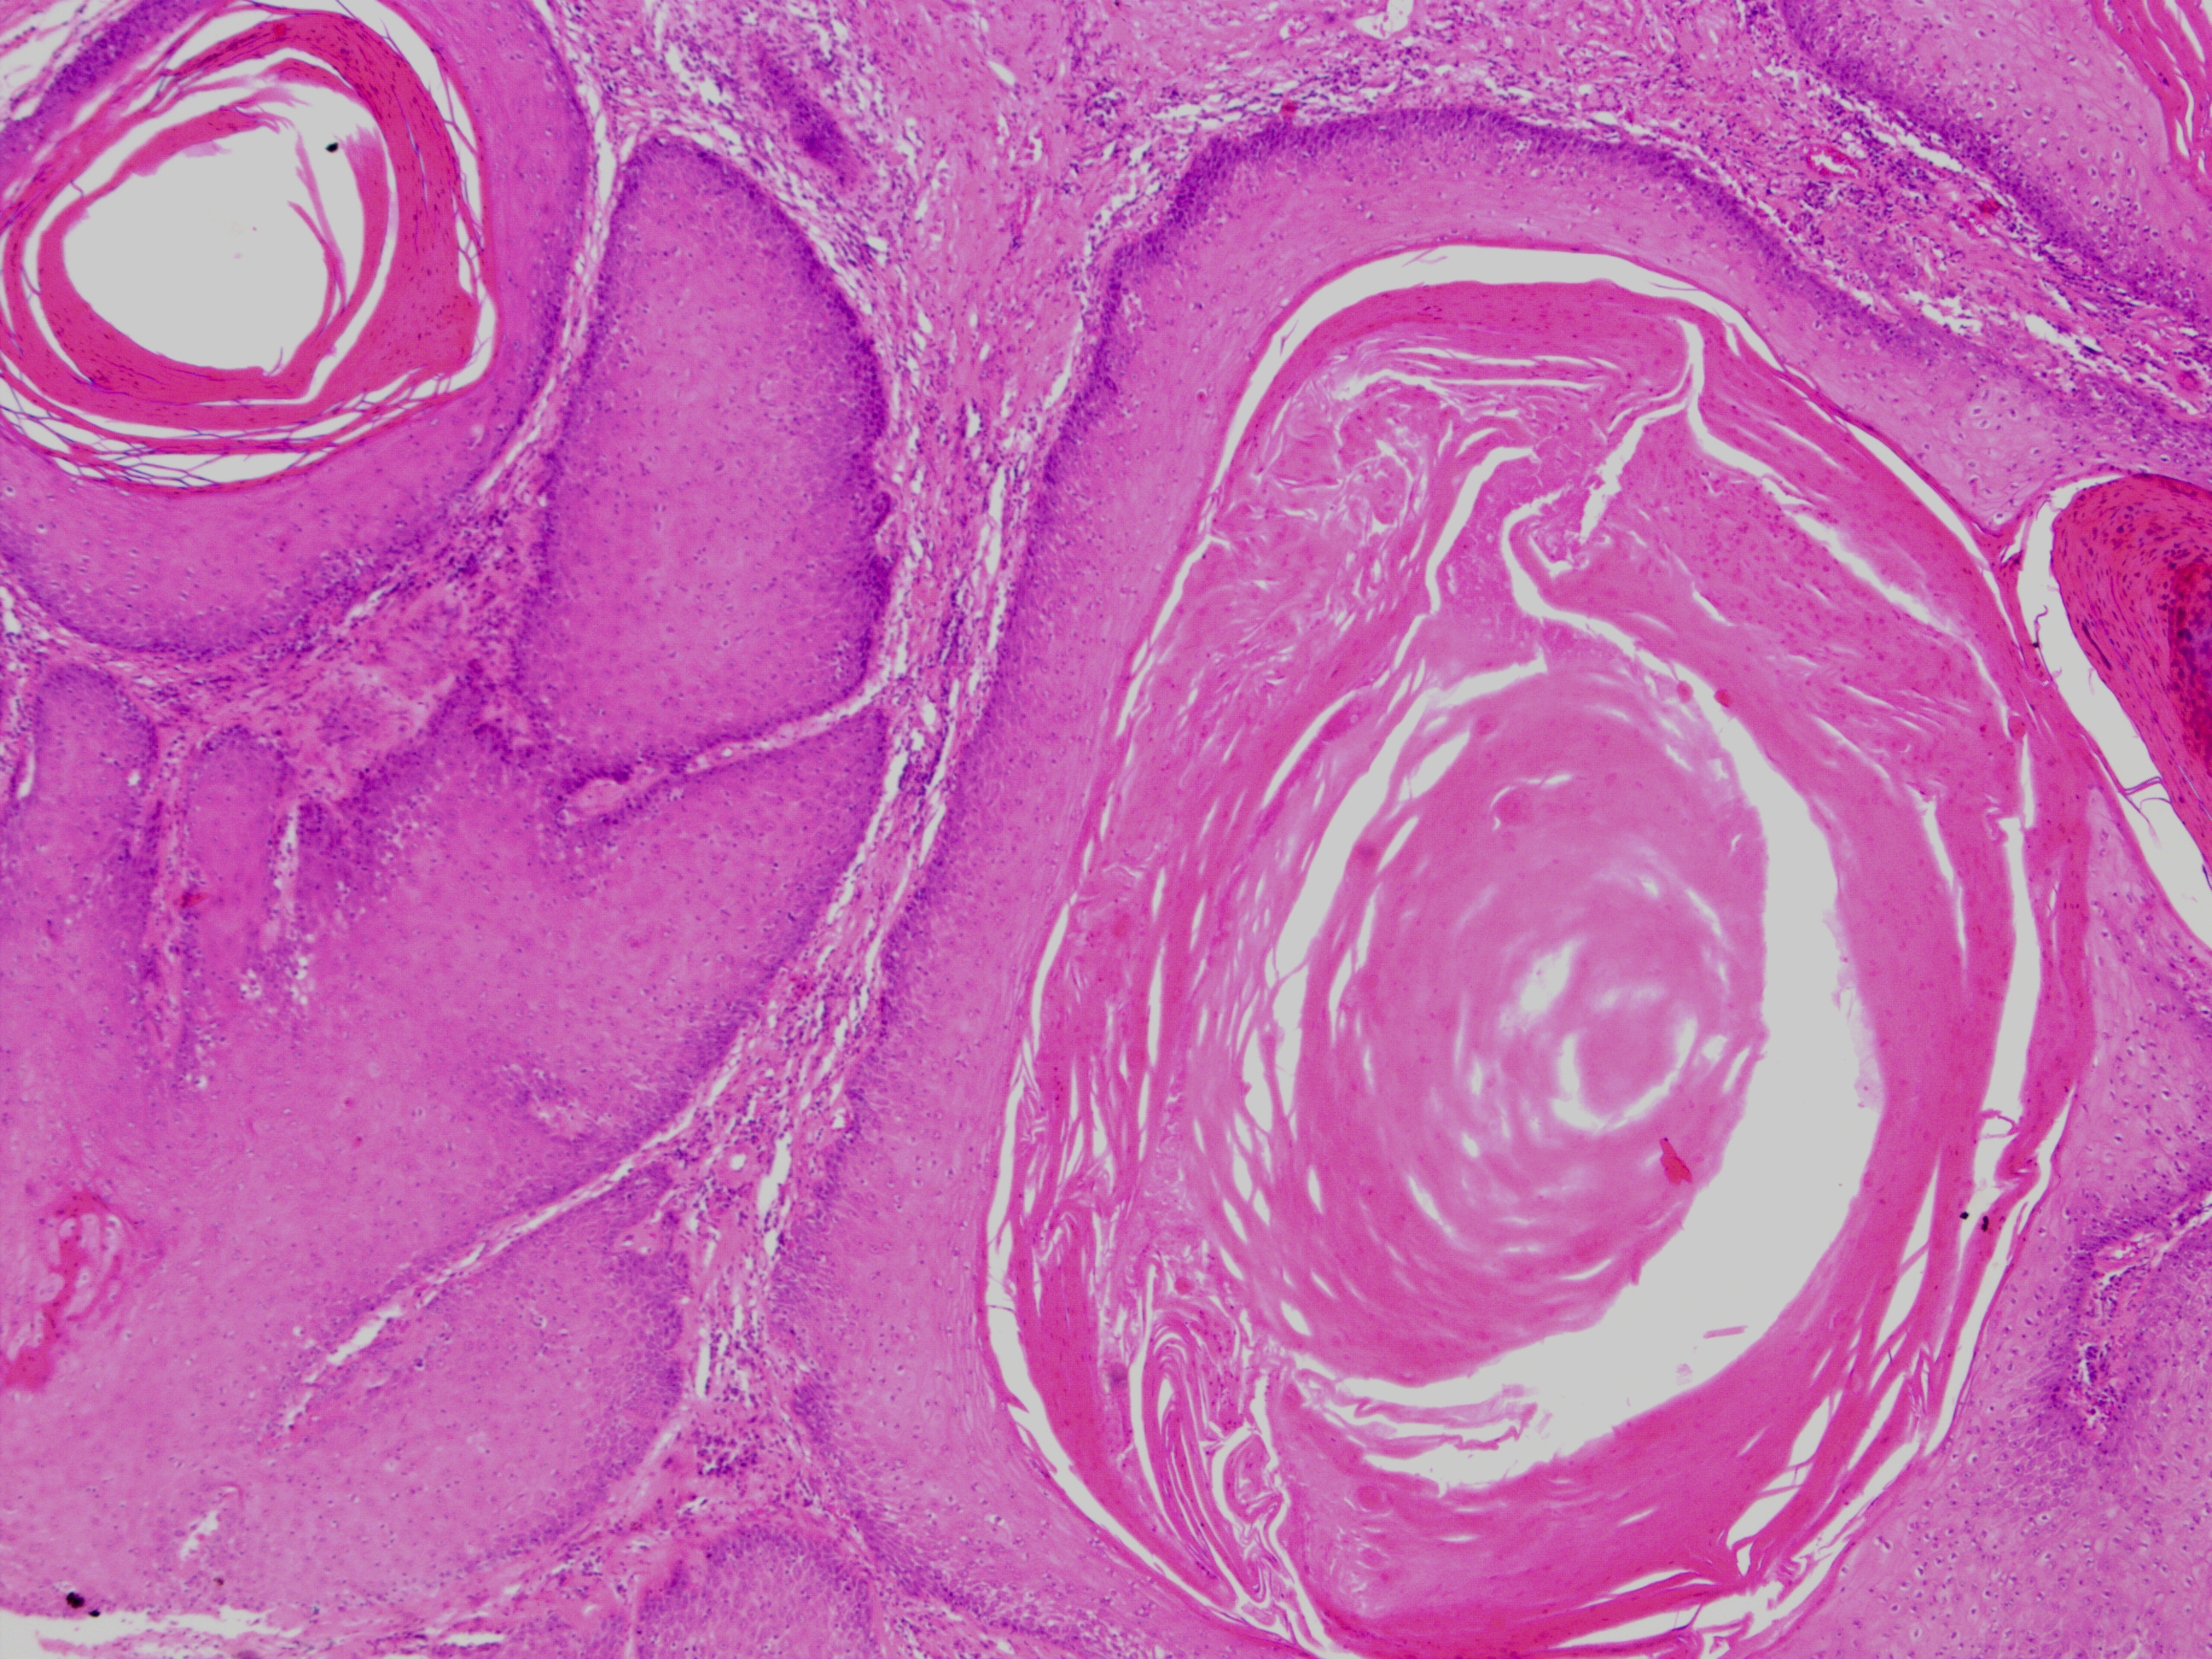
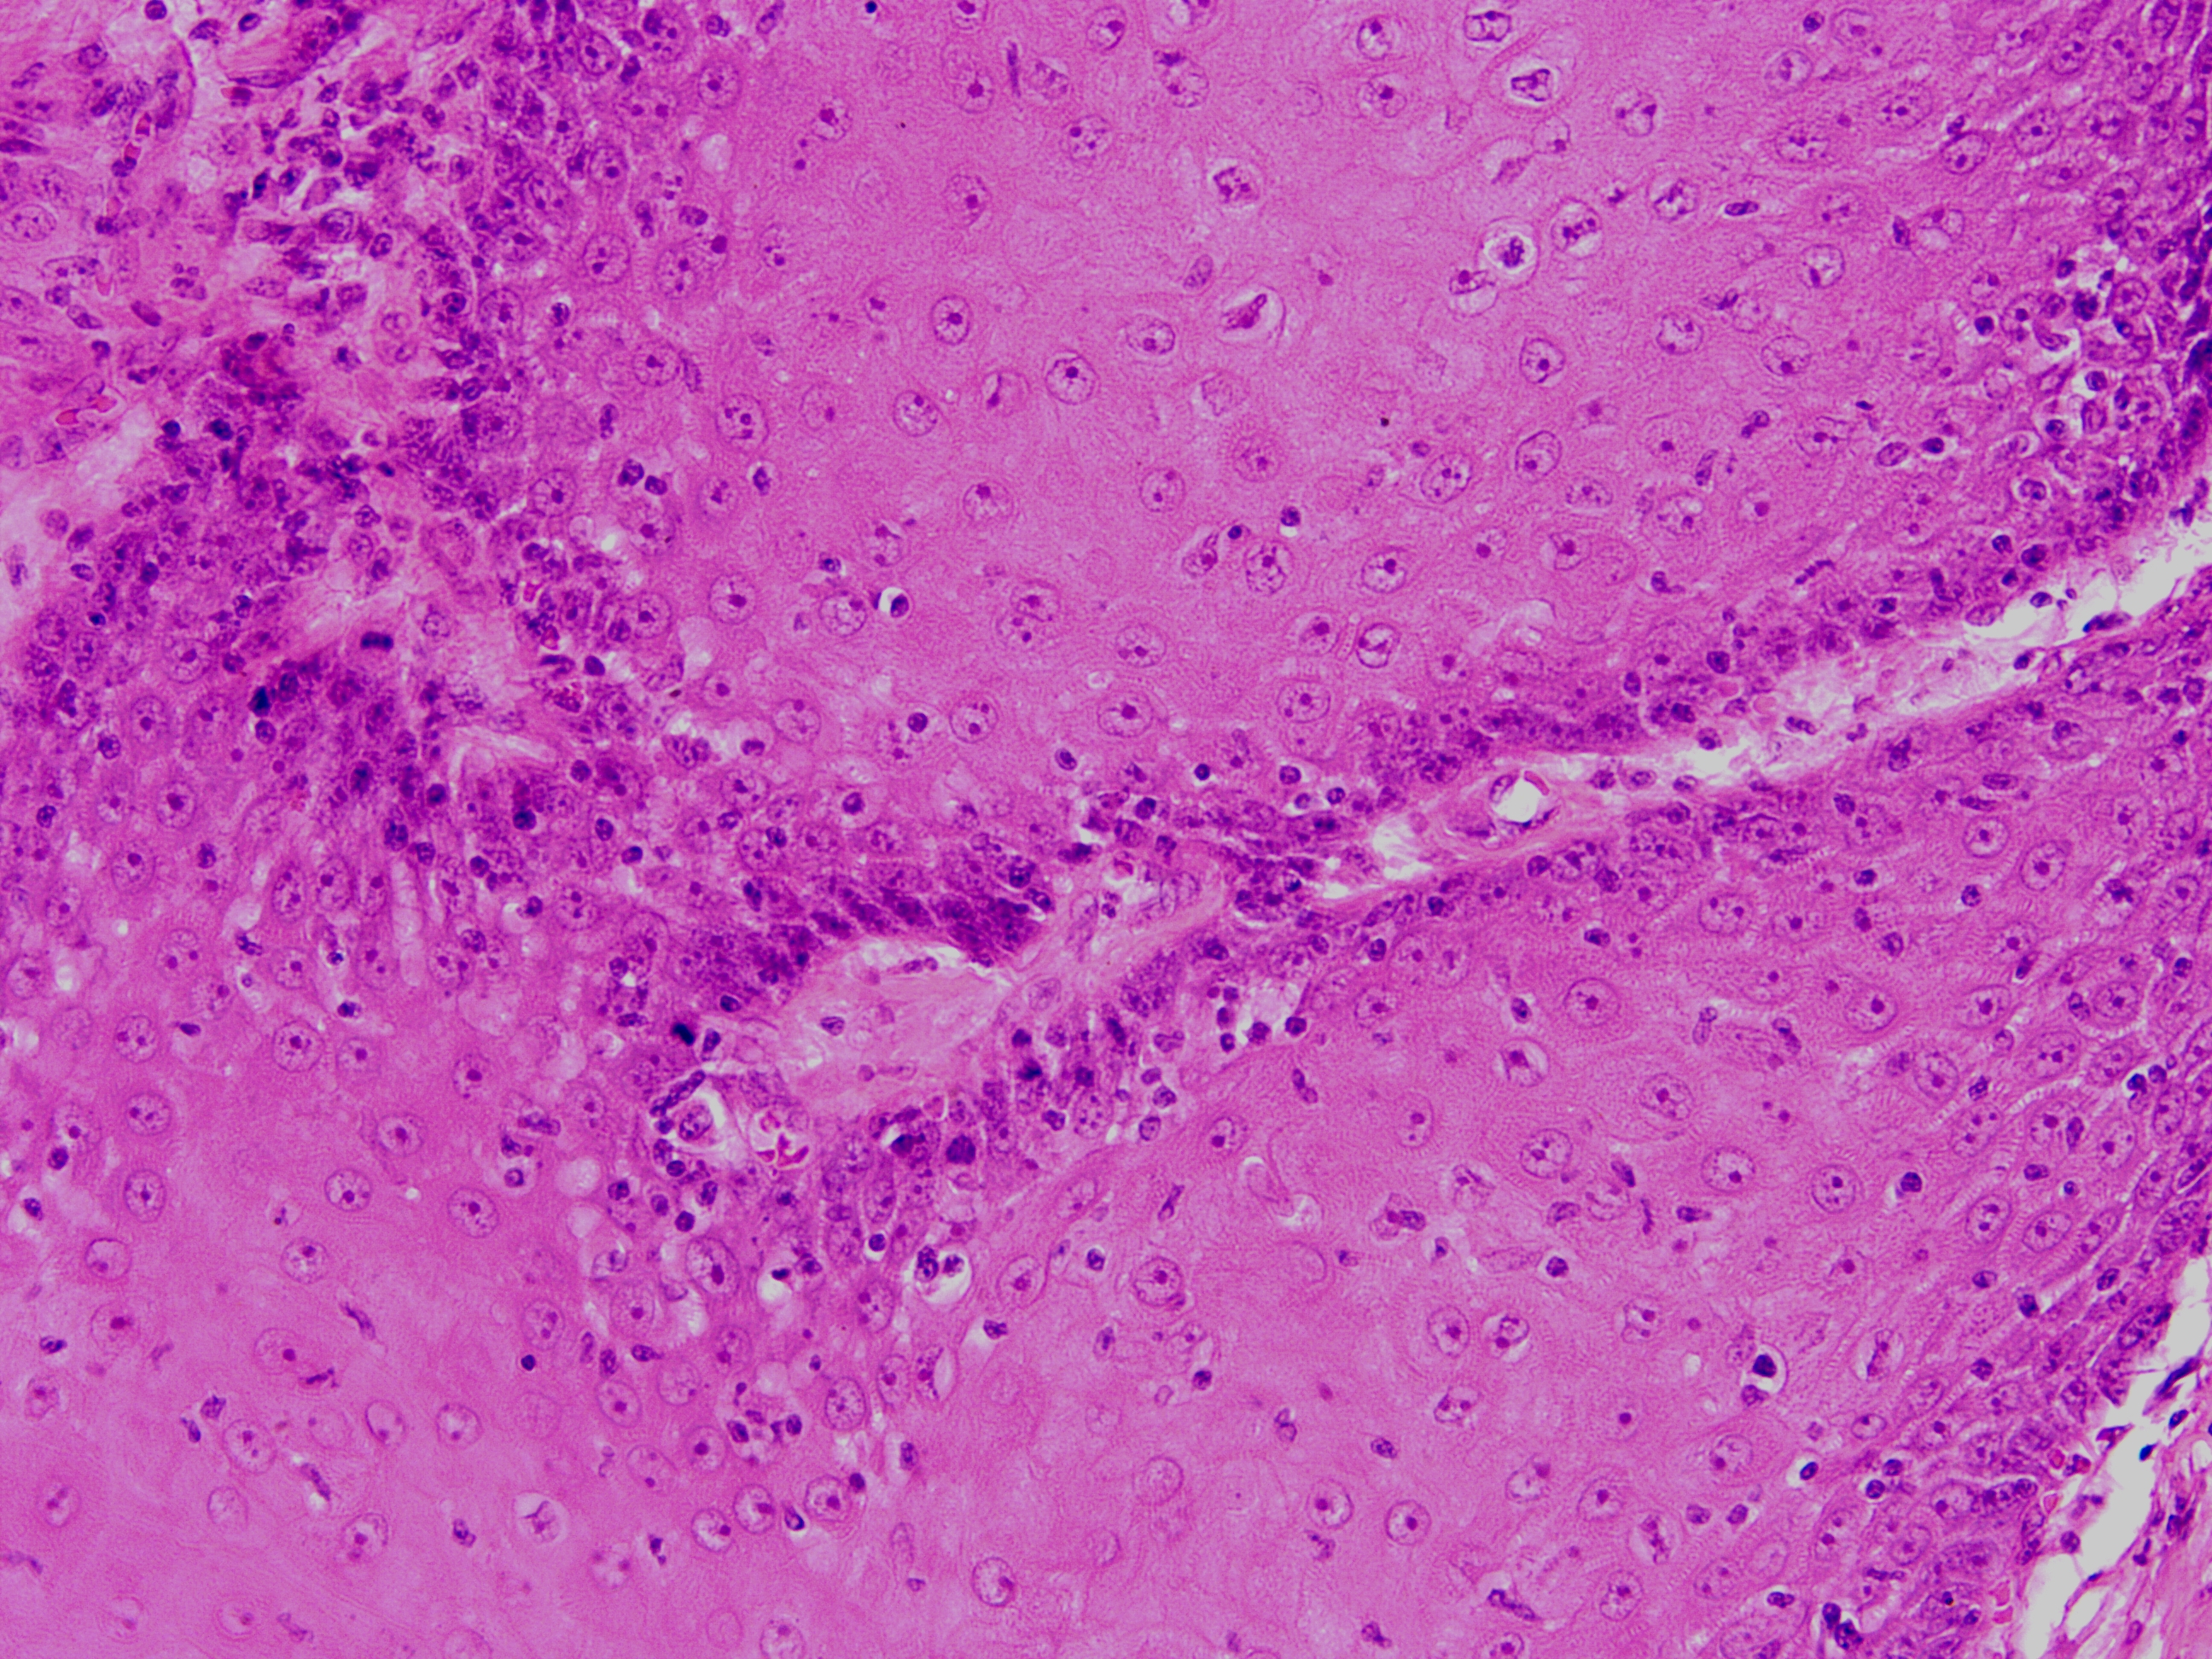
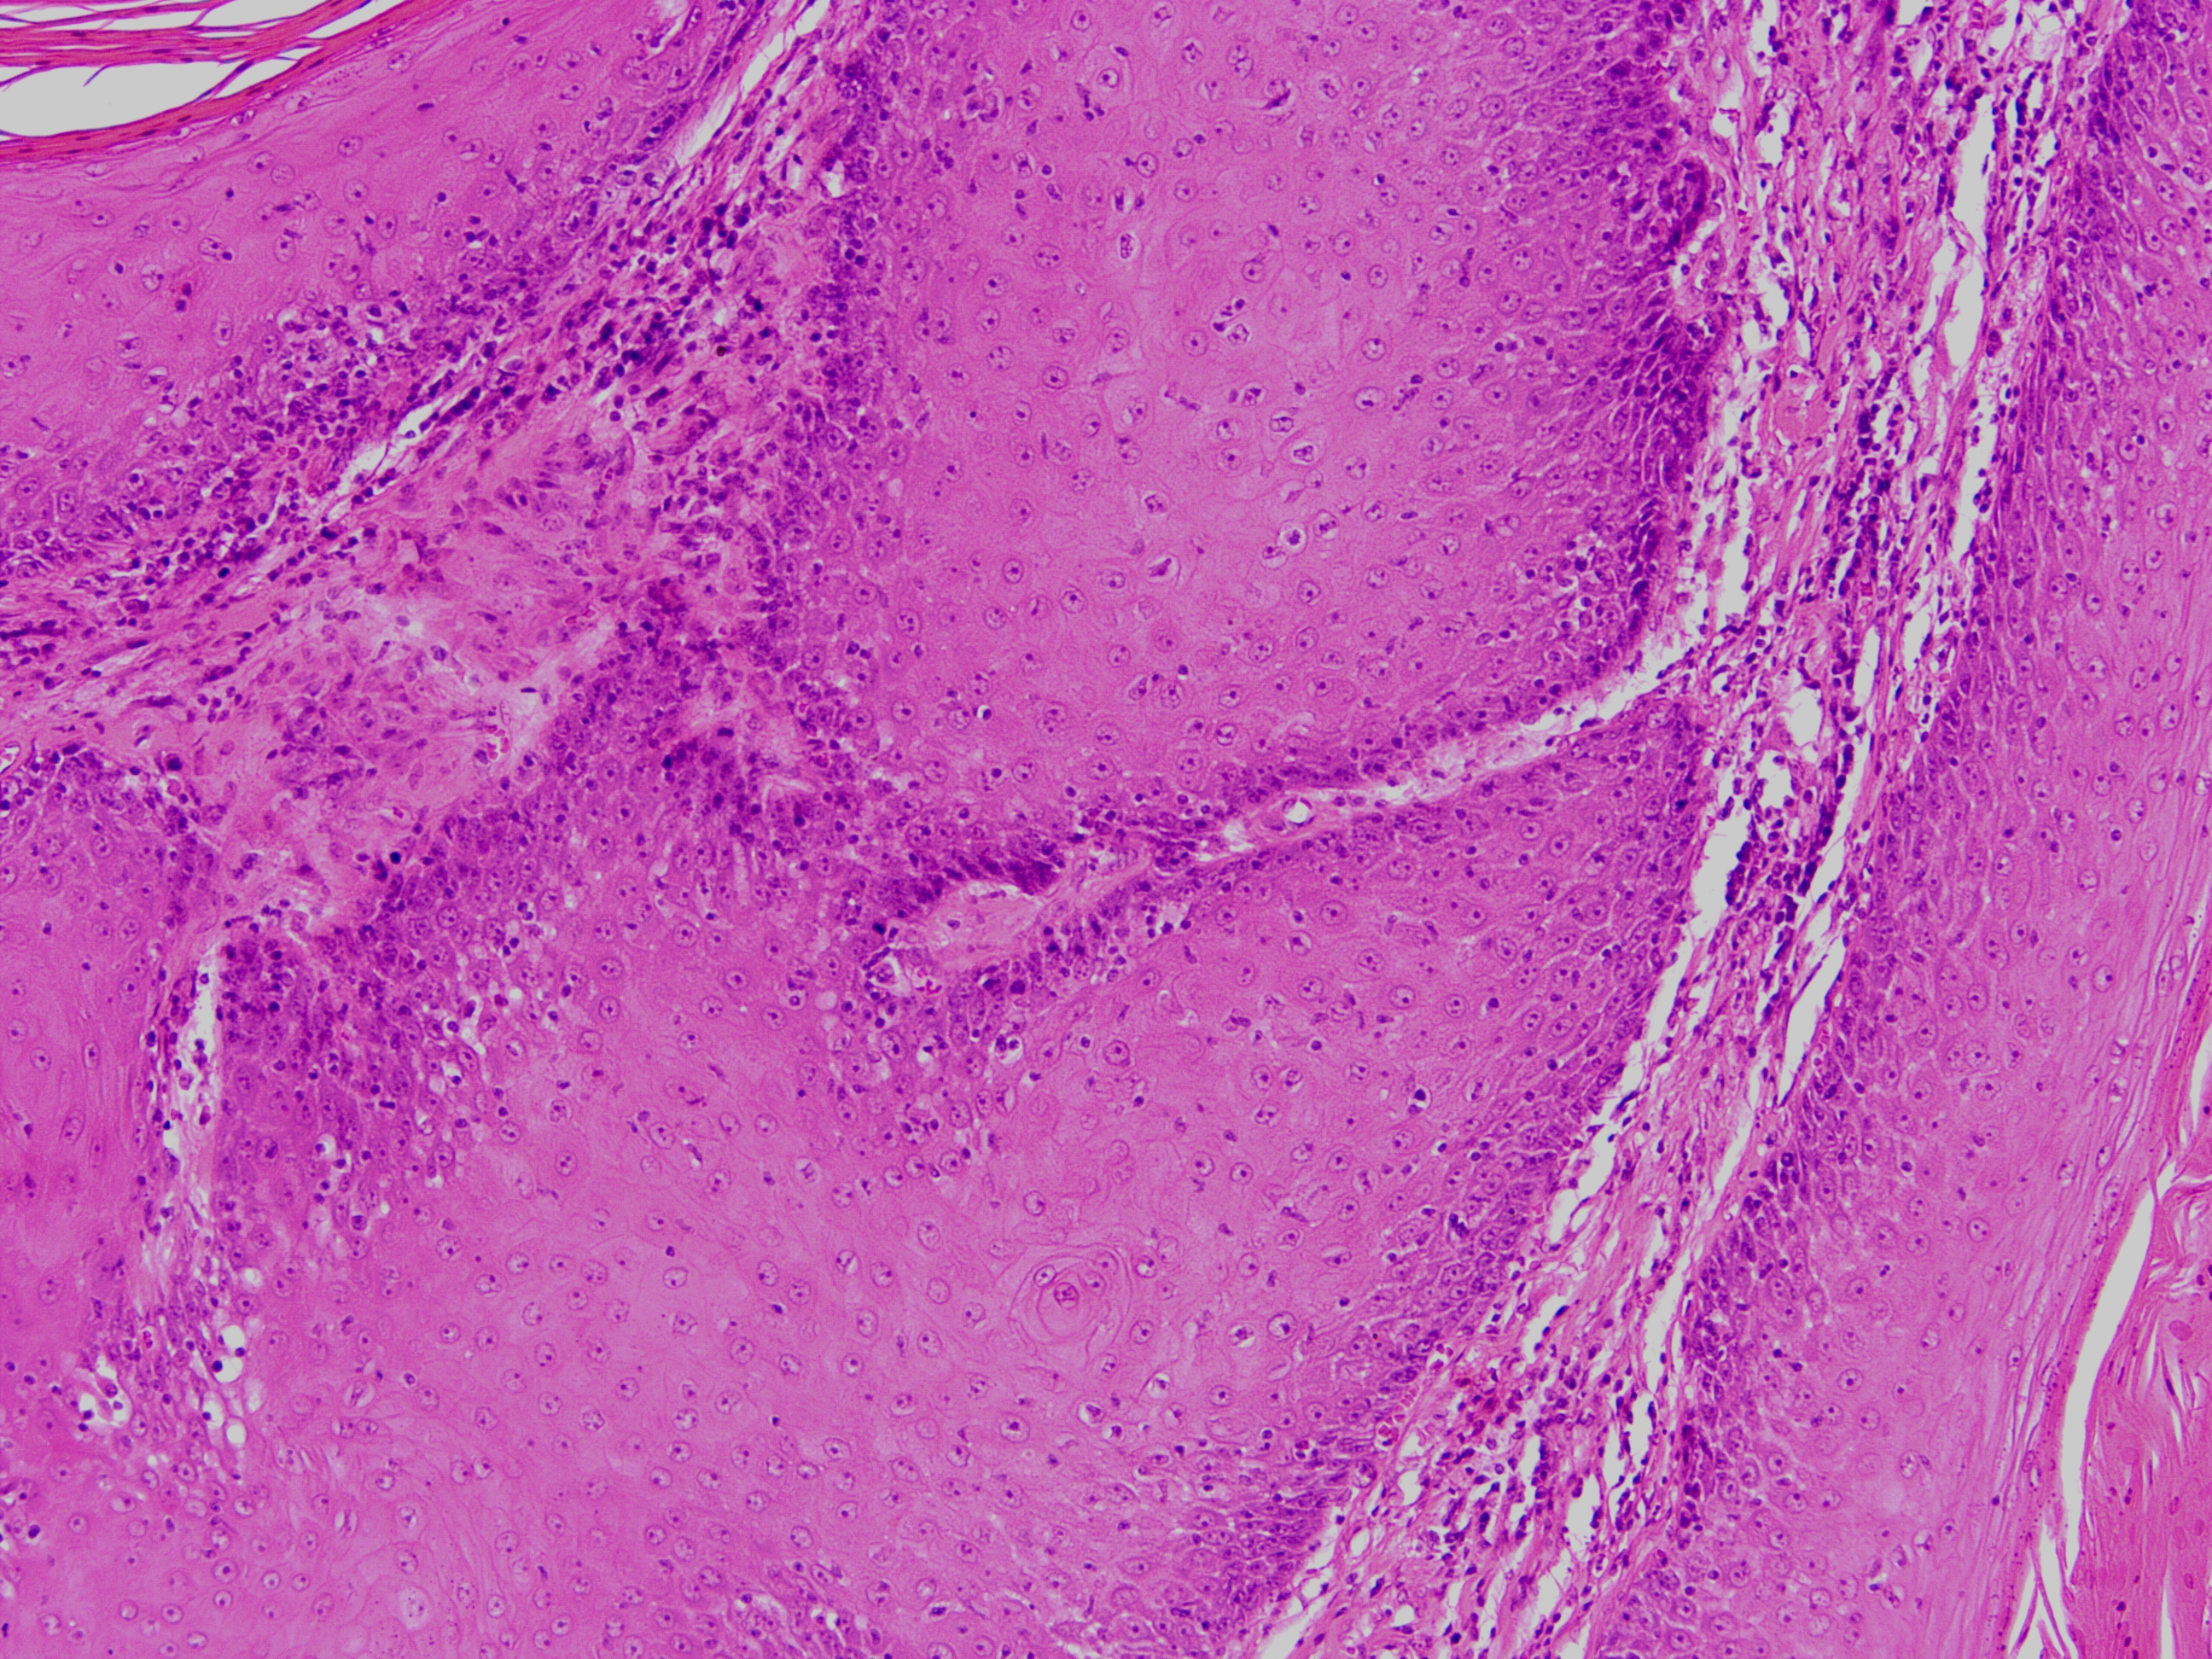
Light microscopy, hematoxylin and eosin stain, tissue from the buccal mucosa. In view is the core of the tumor using 4x, 20x and 10x objectives, in that order.
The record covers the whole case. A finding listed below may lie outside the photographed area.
The patient's tumor was reported as well differentiated squamous cell carcinoma (G1). The record shows no perineural invasion, intravascular tumor emboli or regional lymph node metastasis. The resection margin was recorded as clear of tumor.